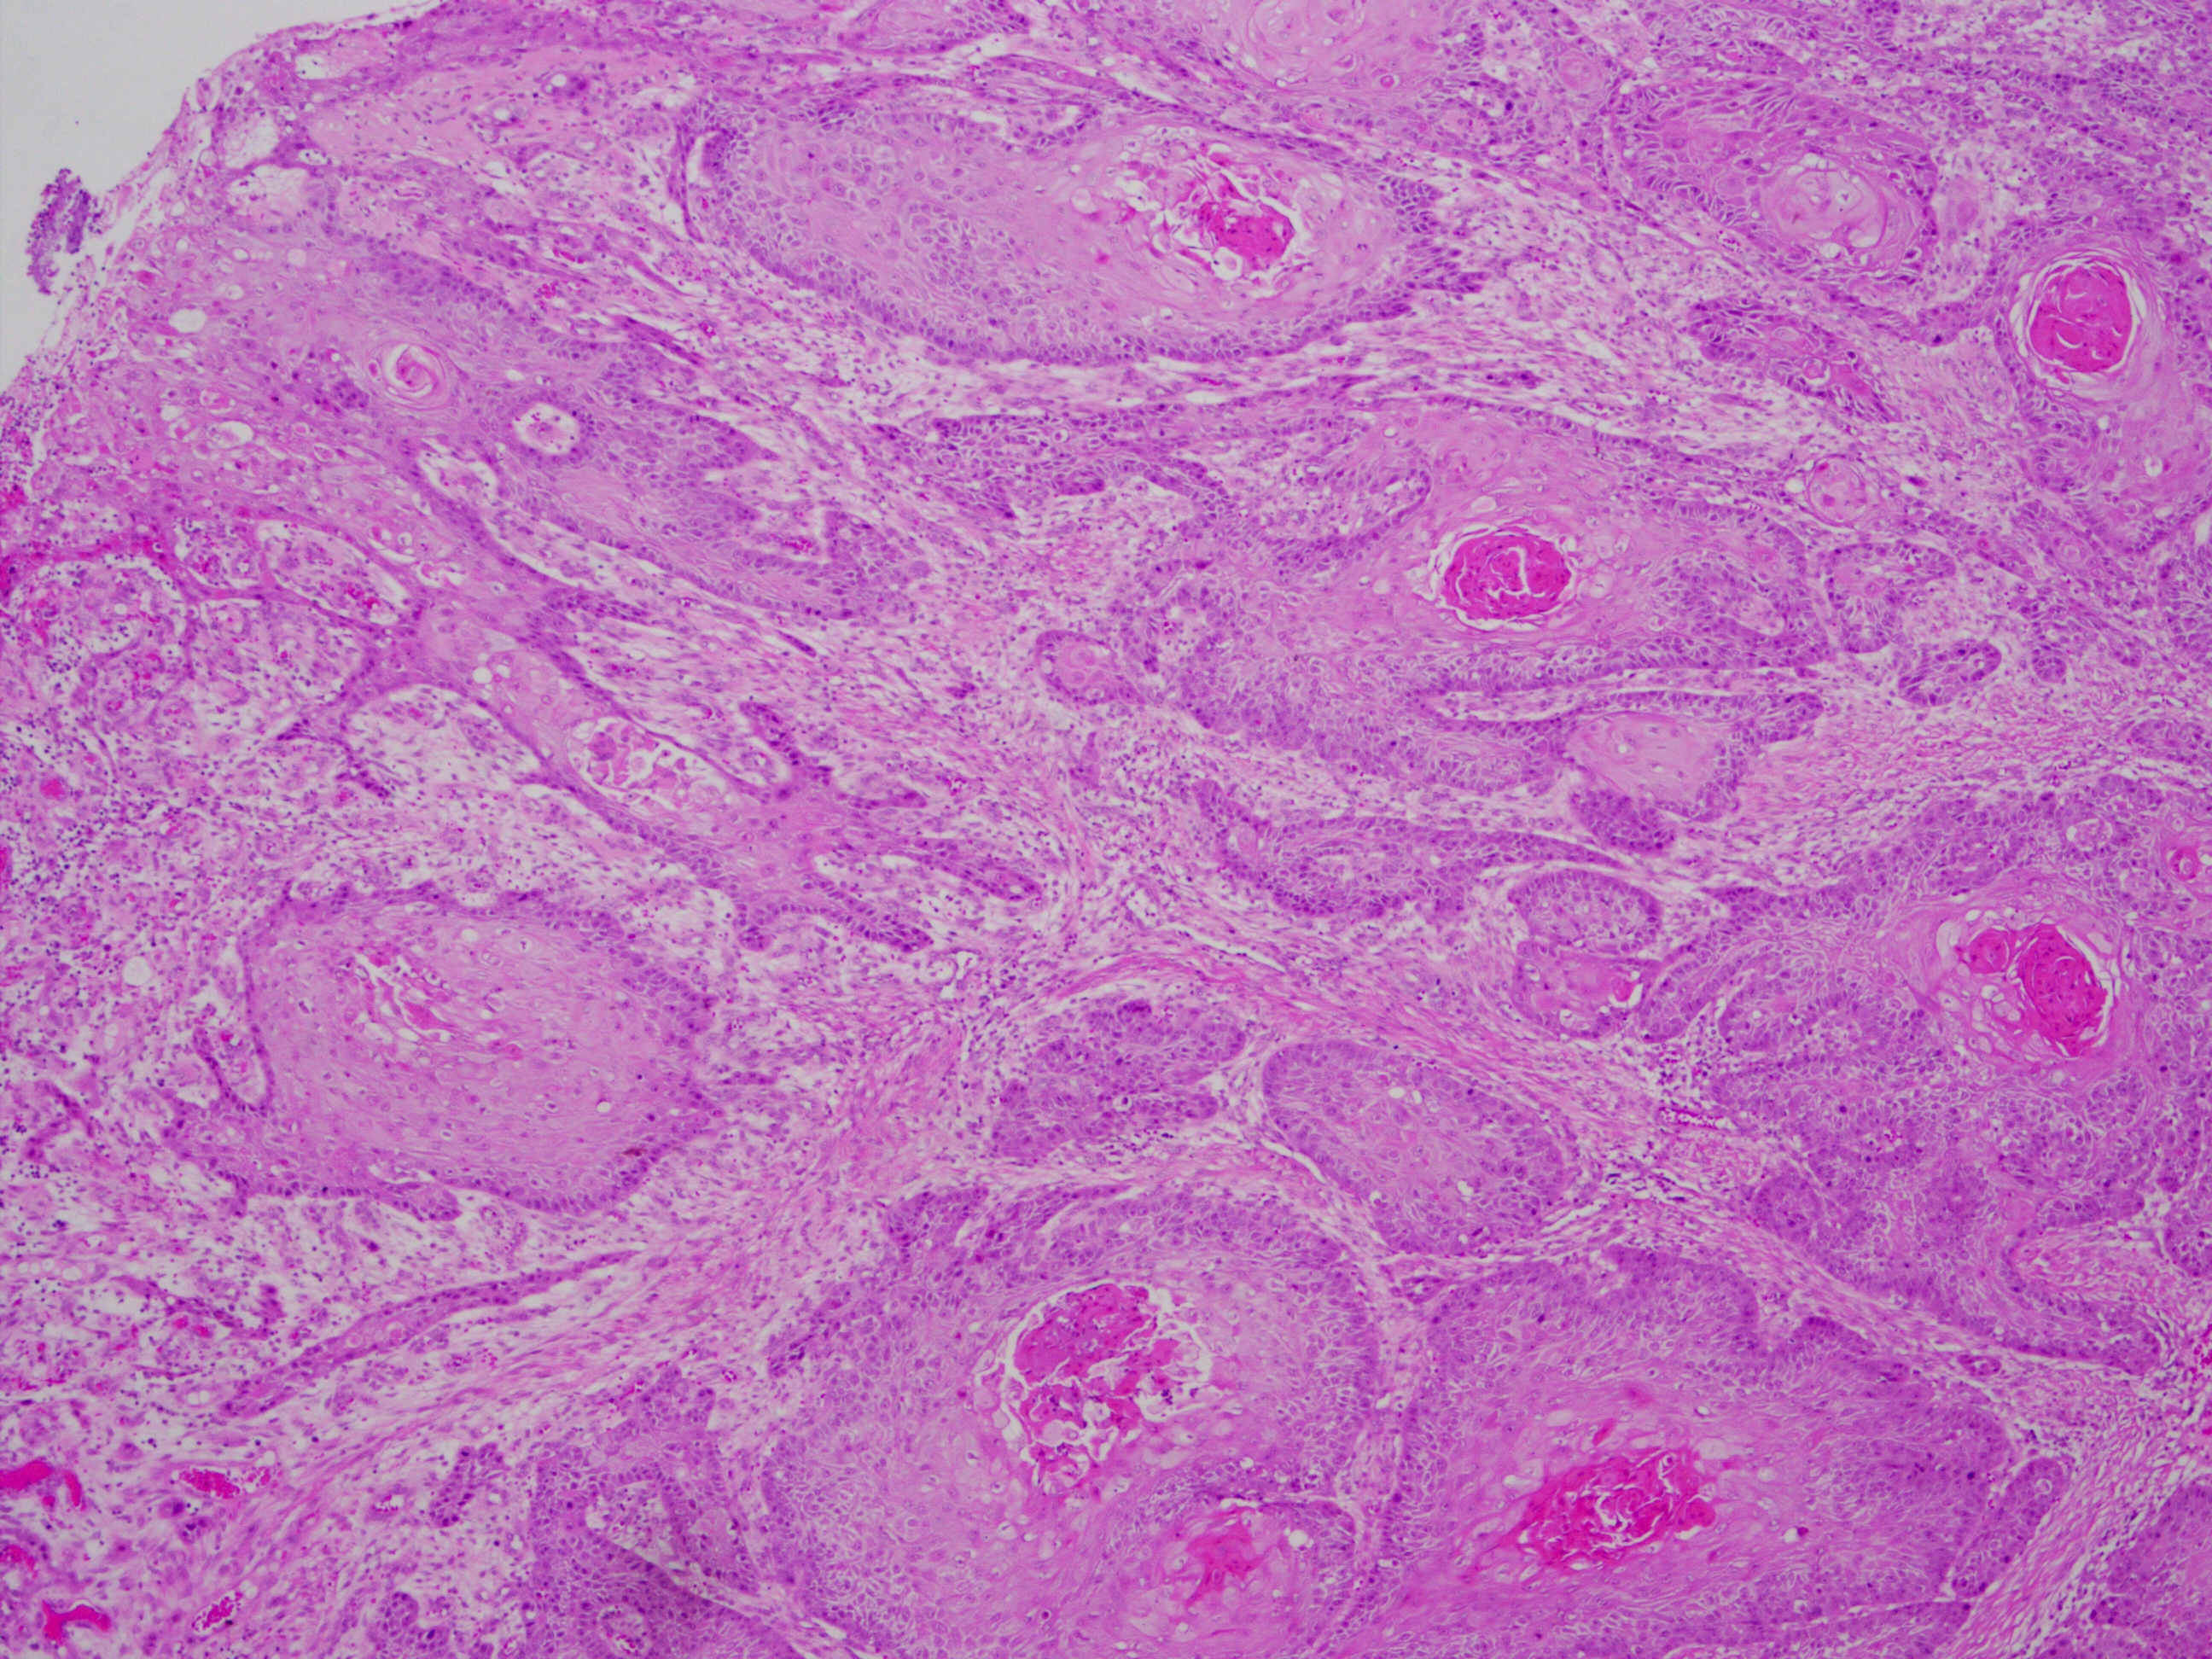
Above: 4x objective.
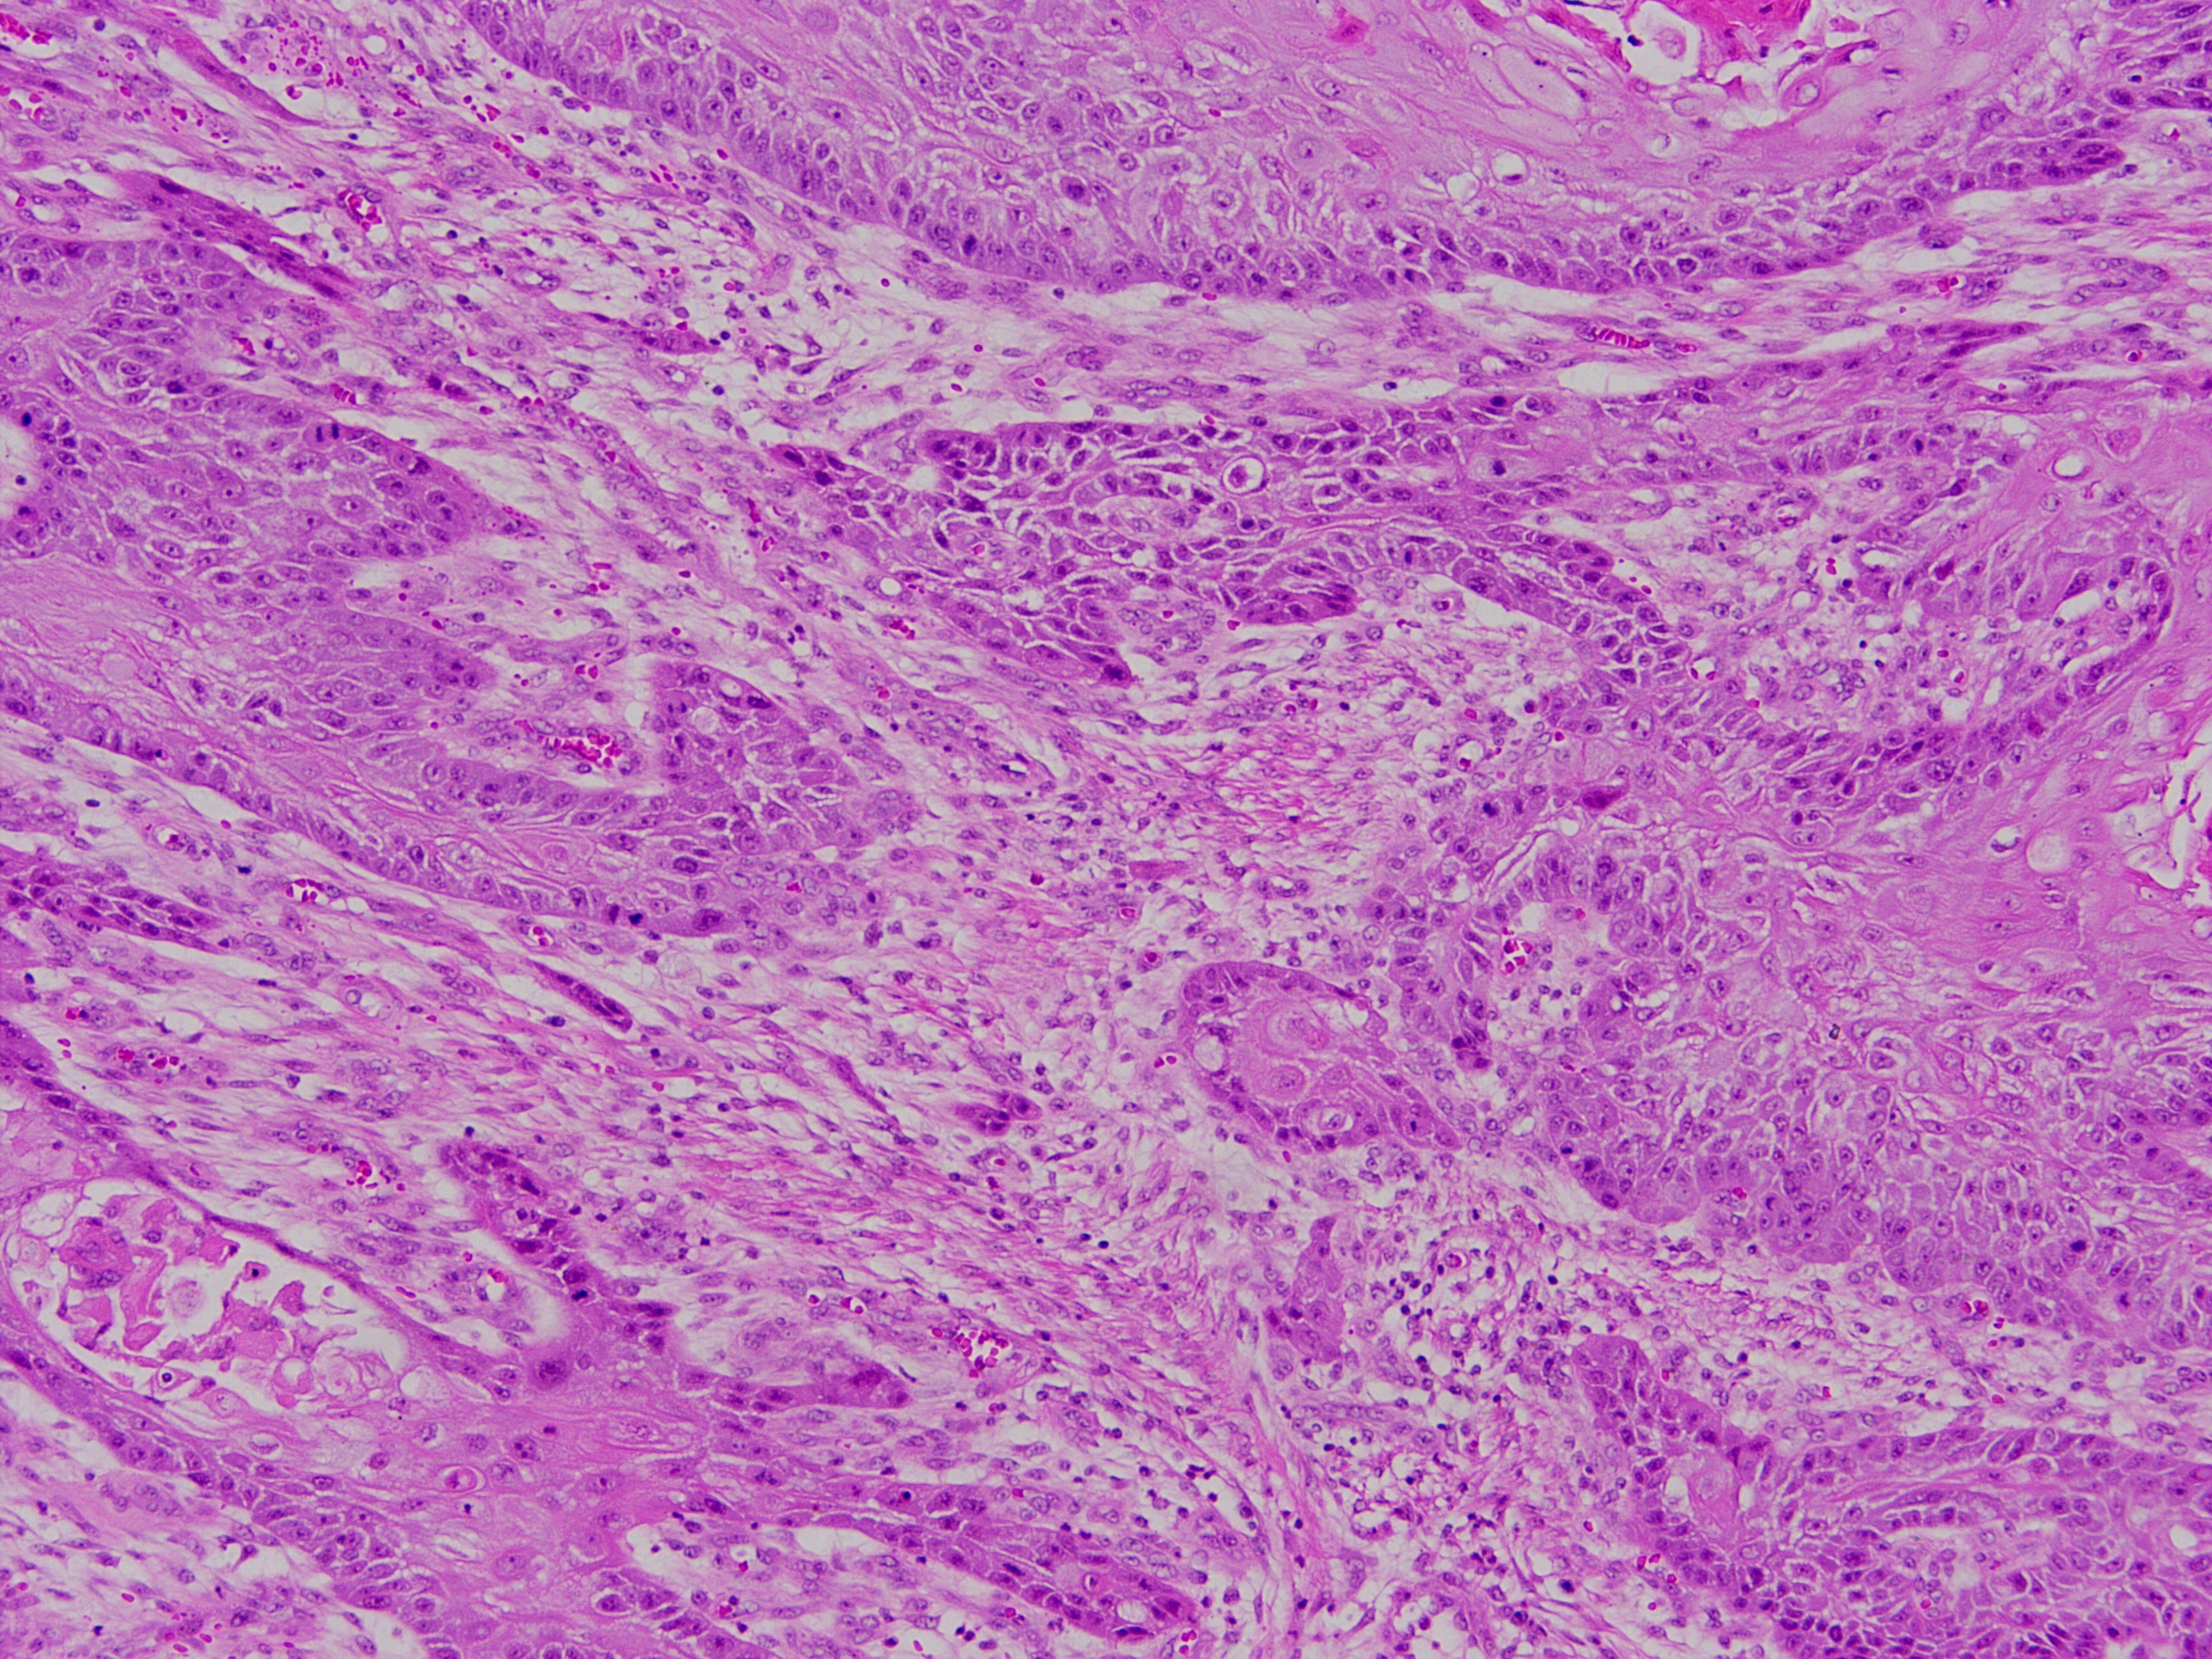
Above: 10x objective.
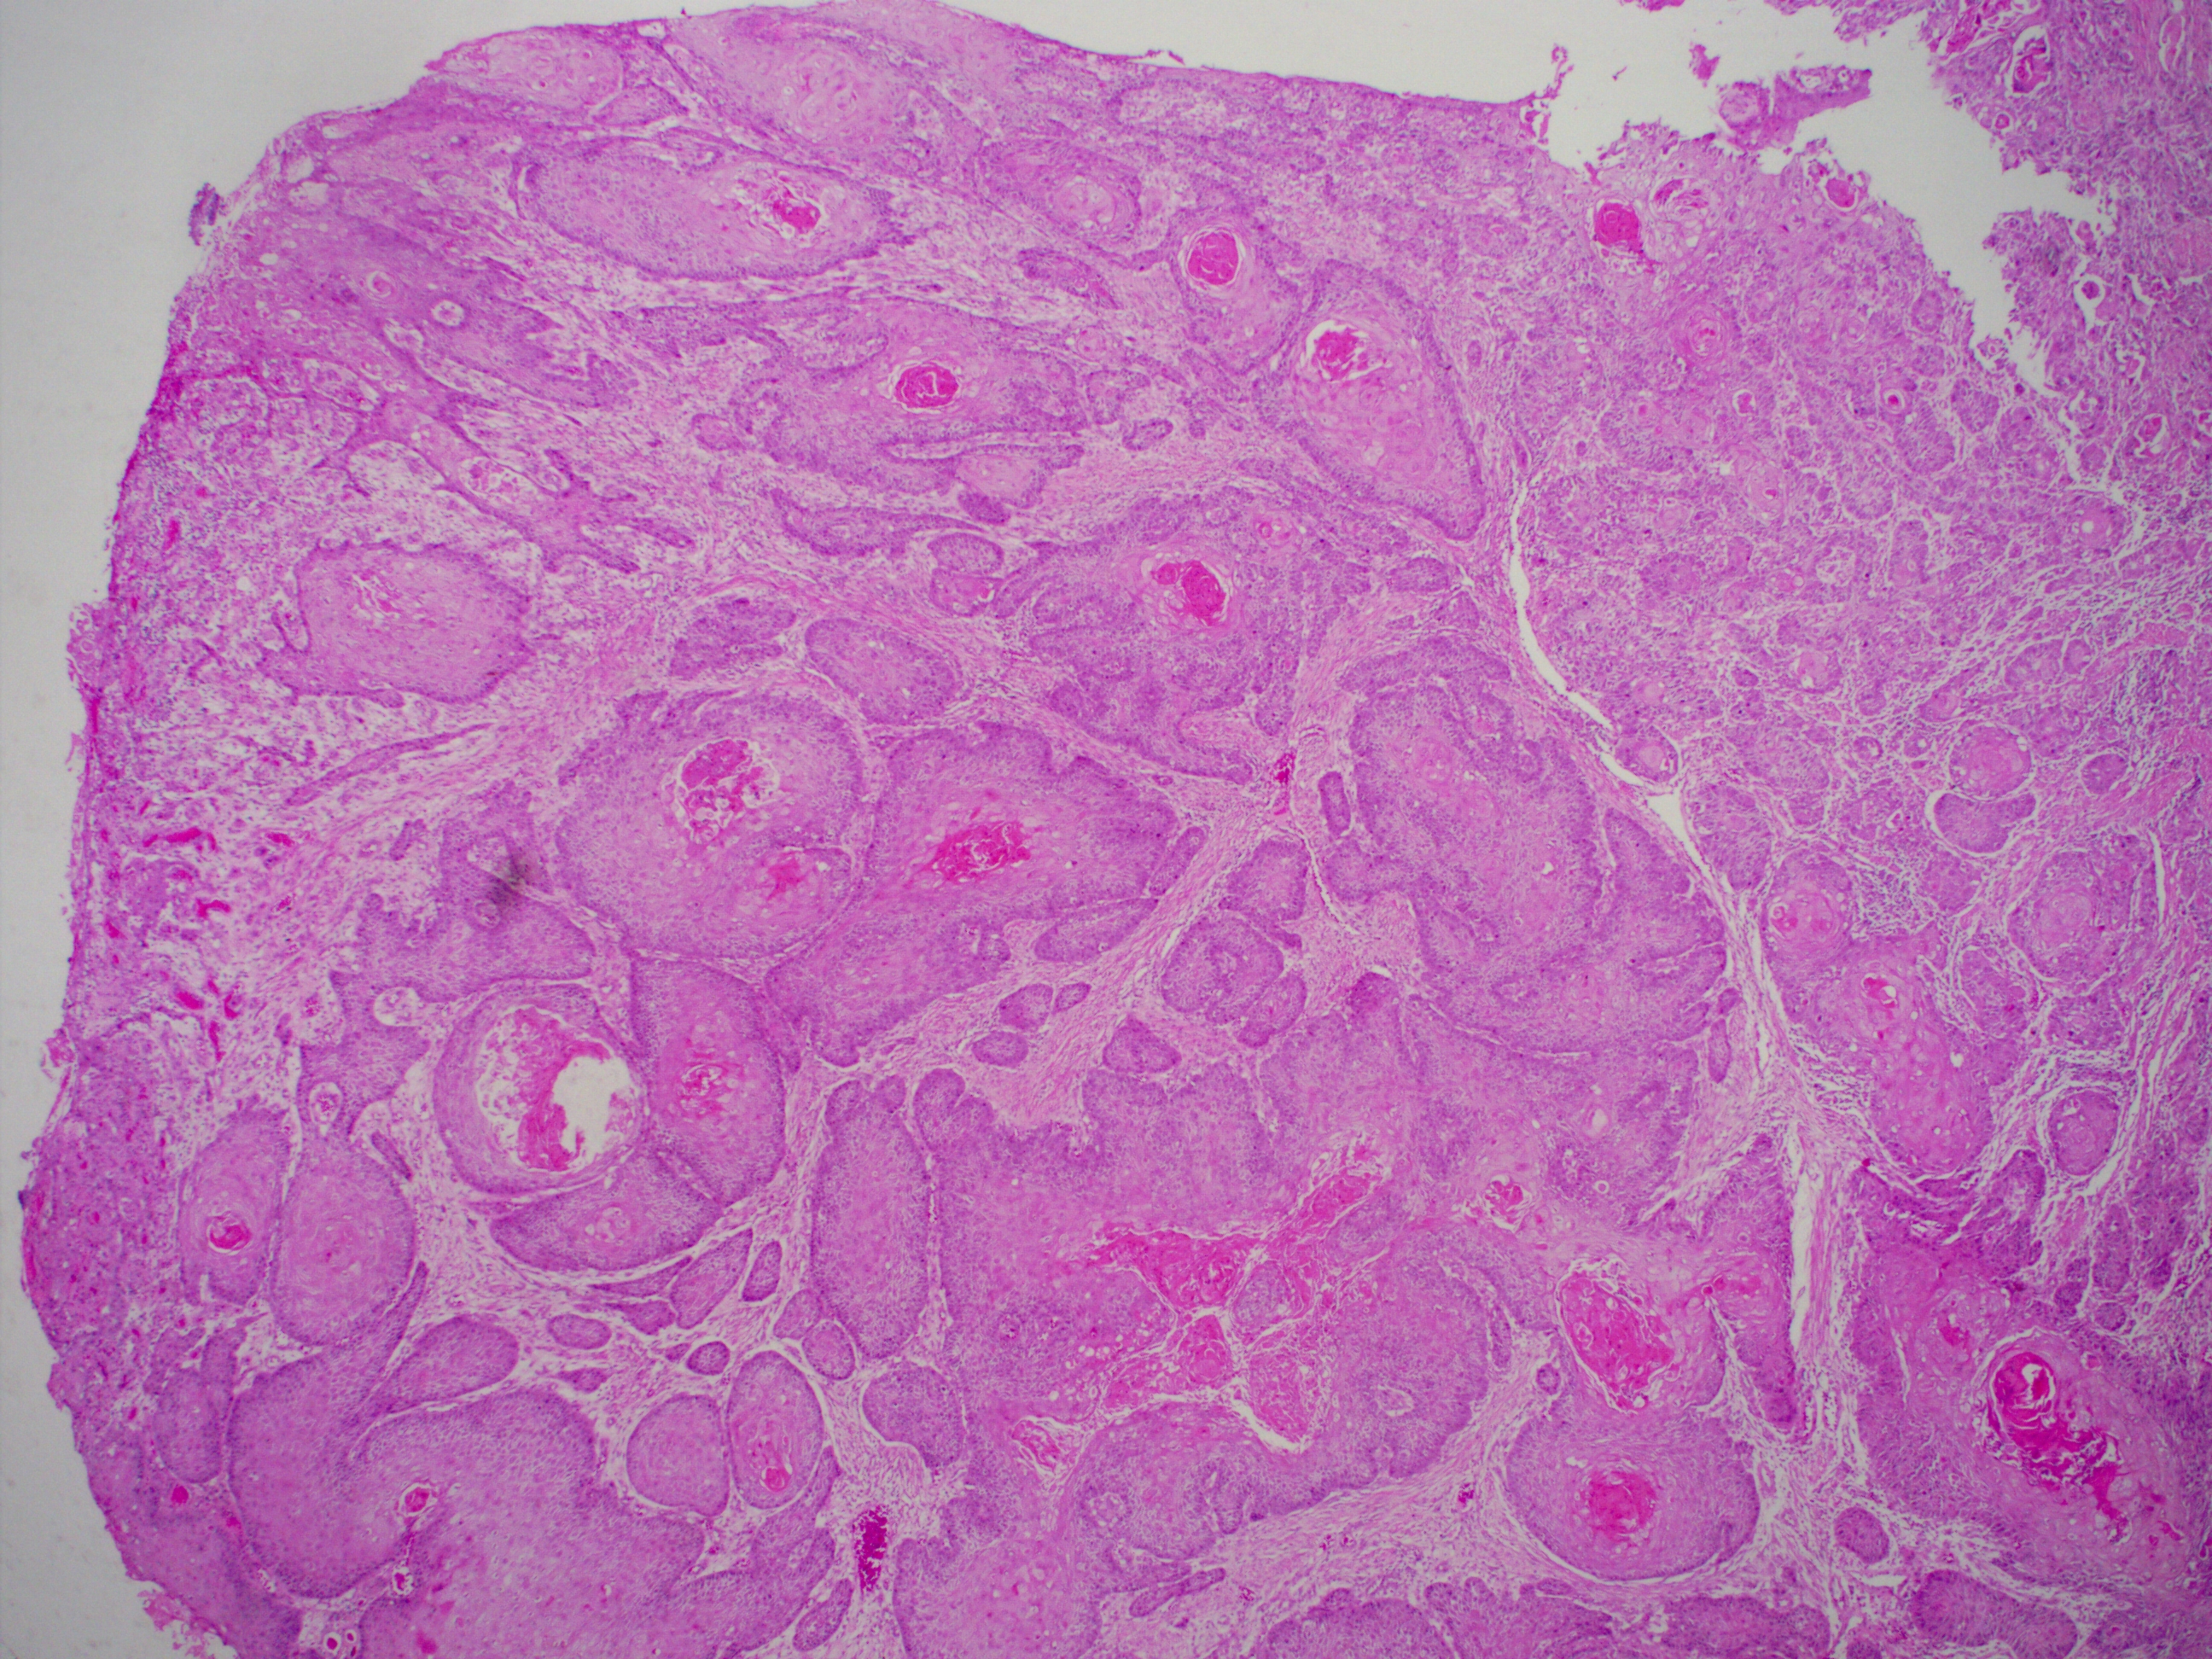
Above: 2x objective.
Formalin-fixed, paraffin-embedded tissue from the gingiva or jaw, stained with H&E; three microscope photos from the tumor core.
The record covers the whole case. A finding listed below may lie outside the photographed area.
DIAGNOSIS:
Moderately differentiated squamous cell carcinoma (G2).
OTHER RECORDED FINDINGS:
No evidence of perineural invasion, vascular invasion or lymph node metastasis is recorded. The resection margin was negative.